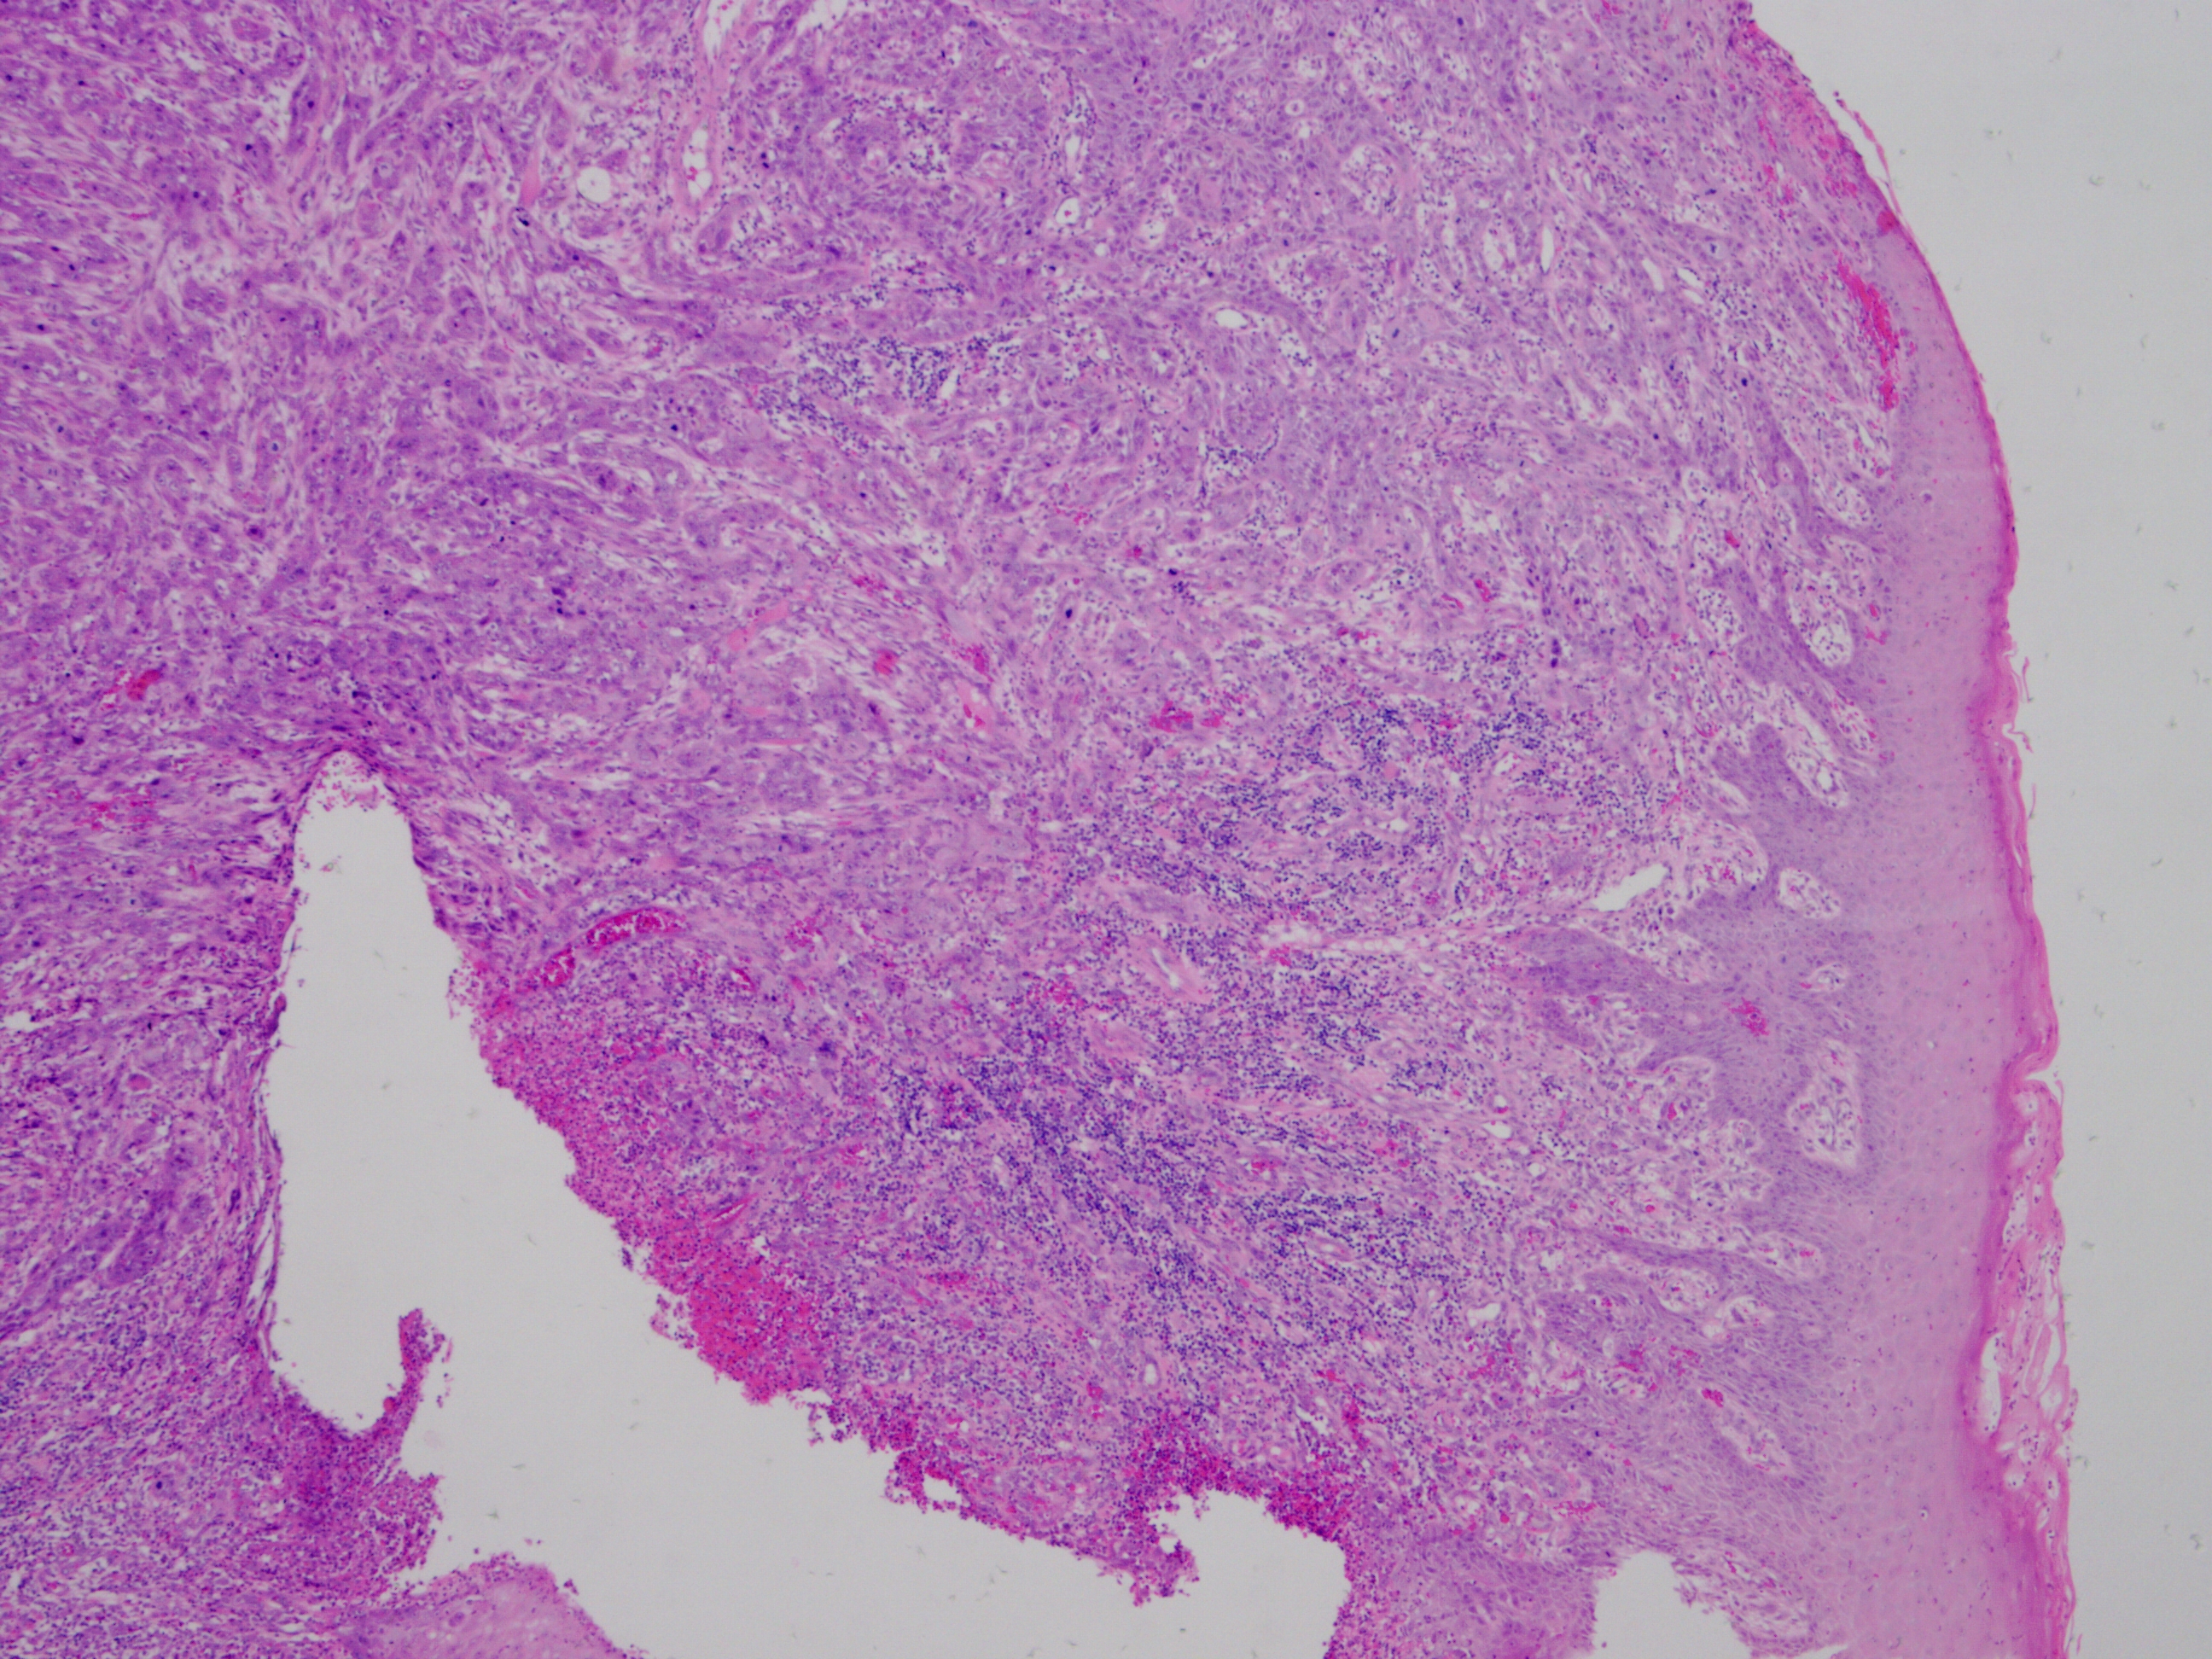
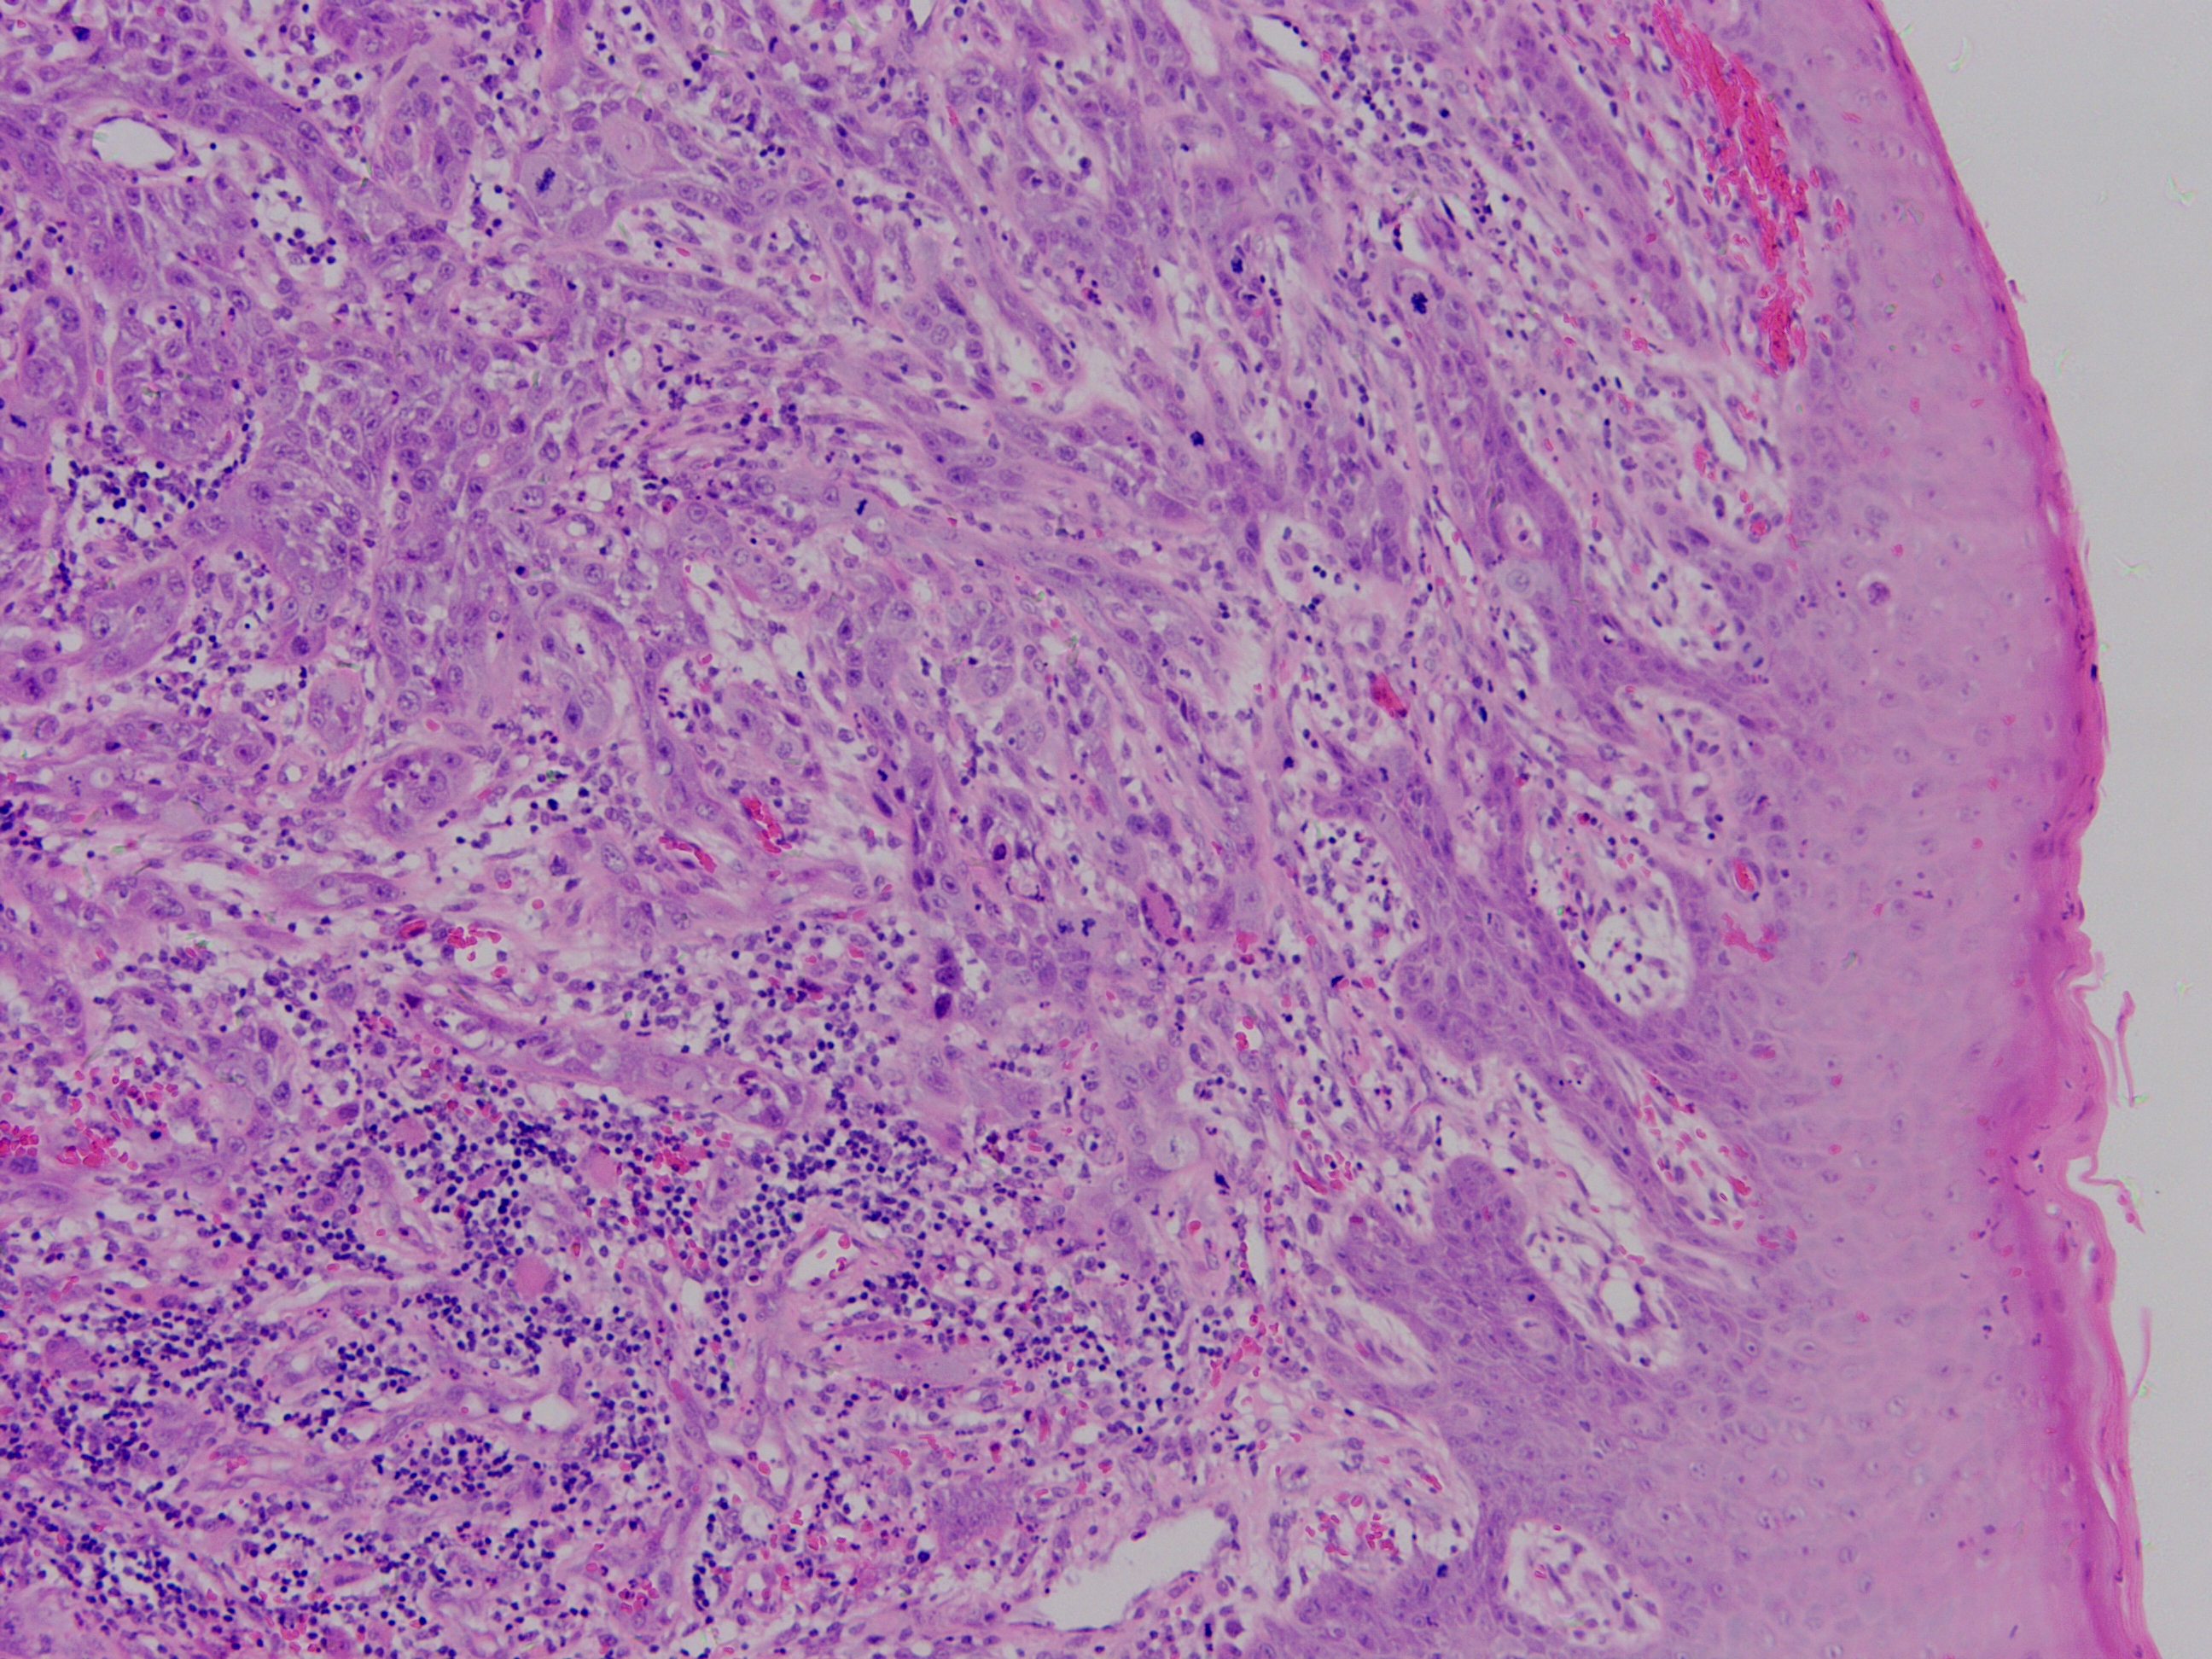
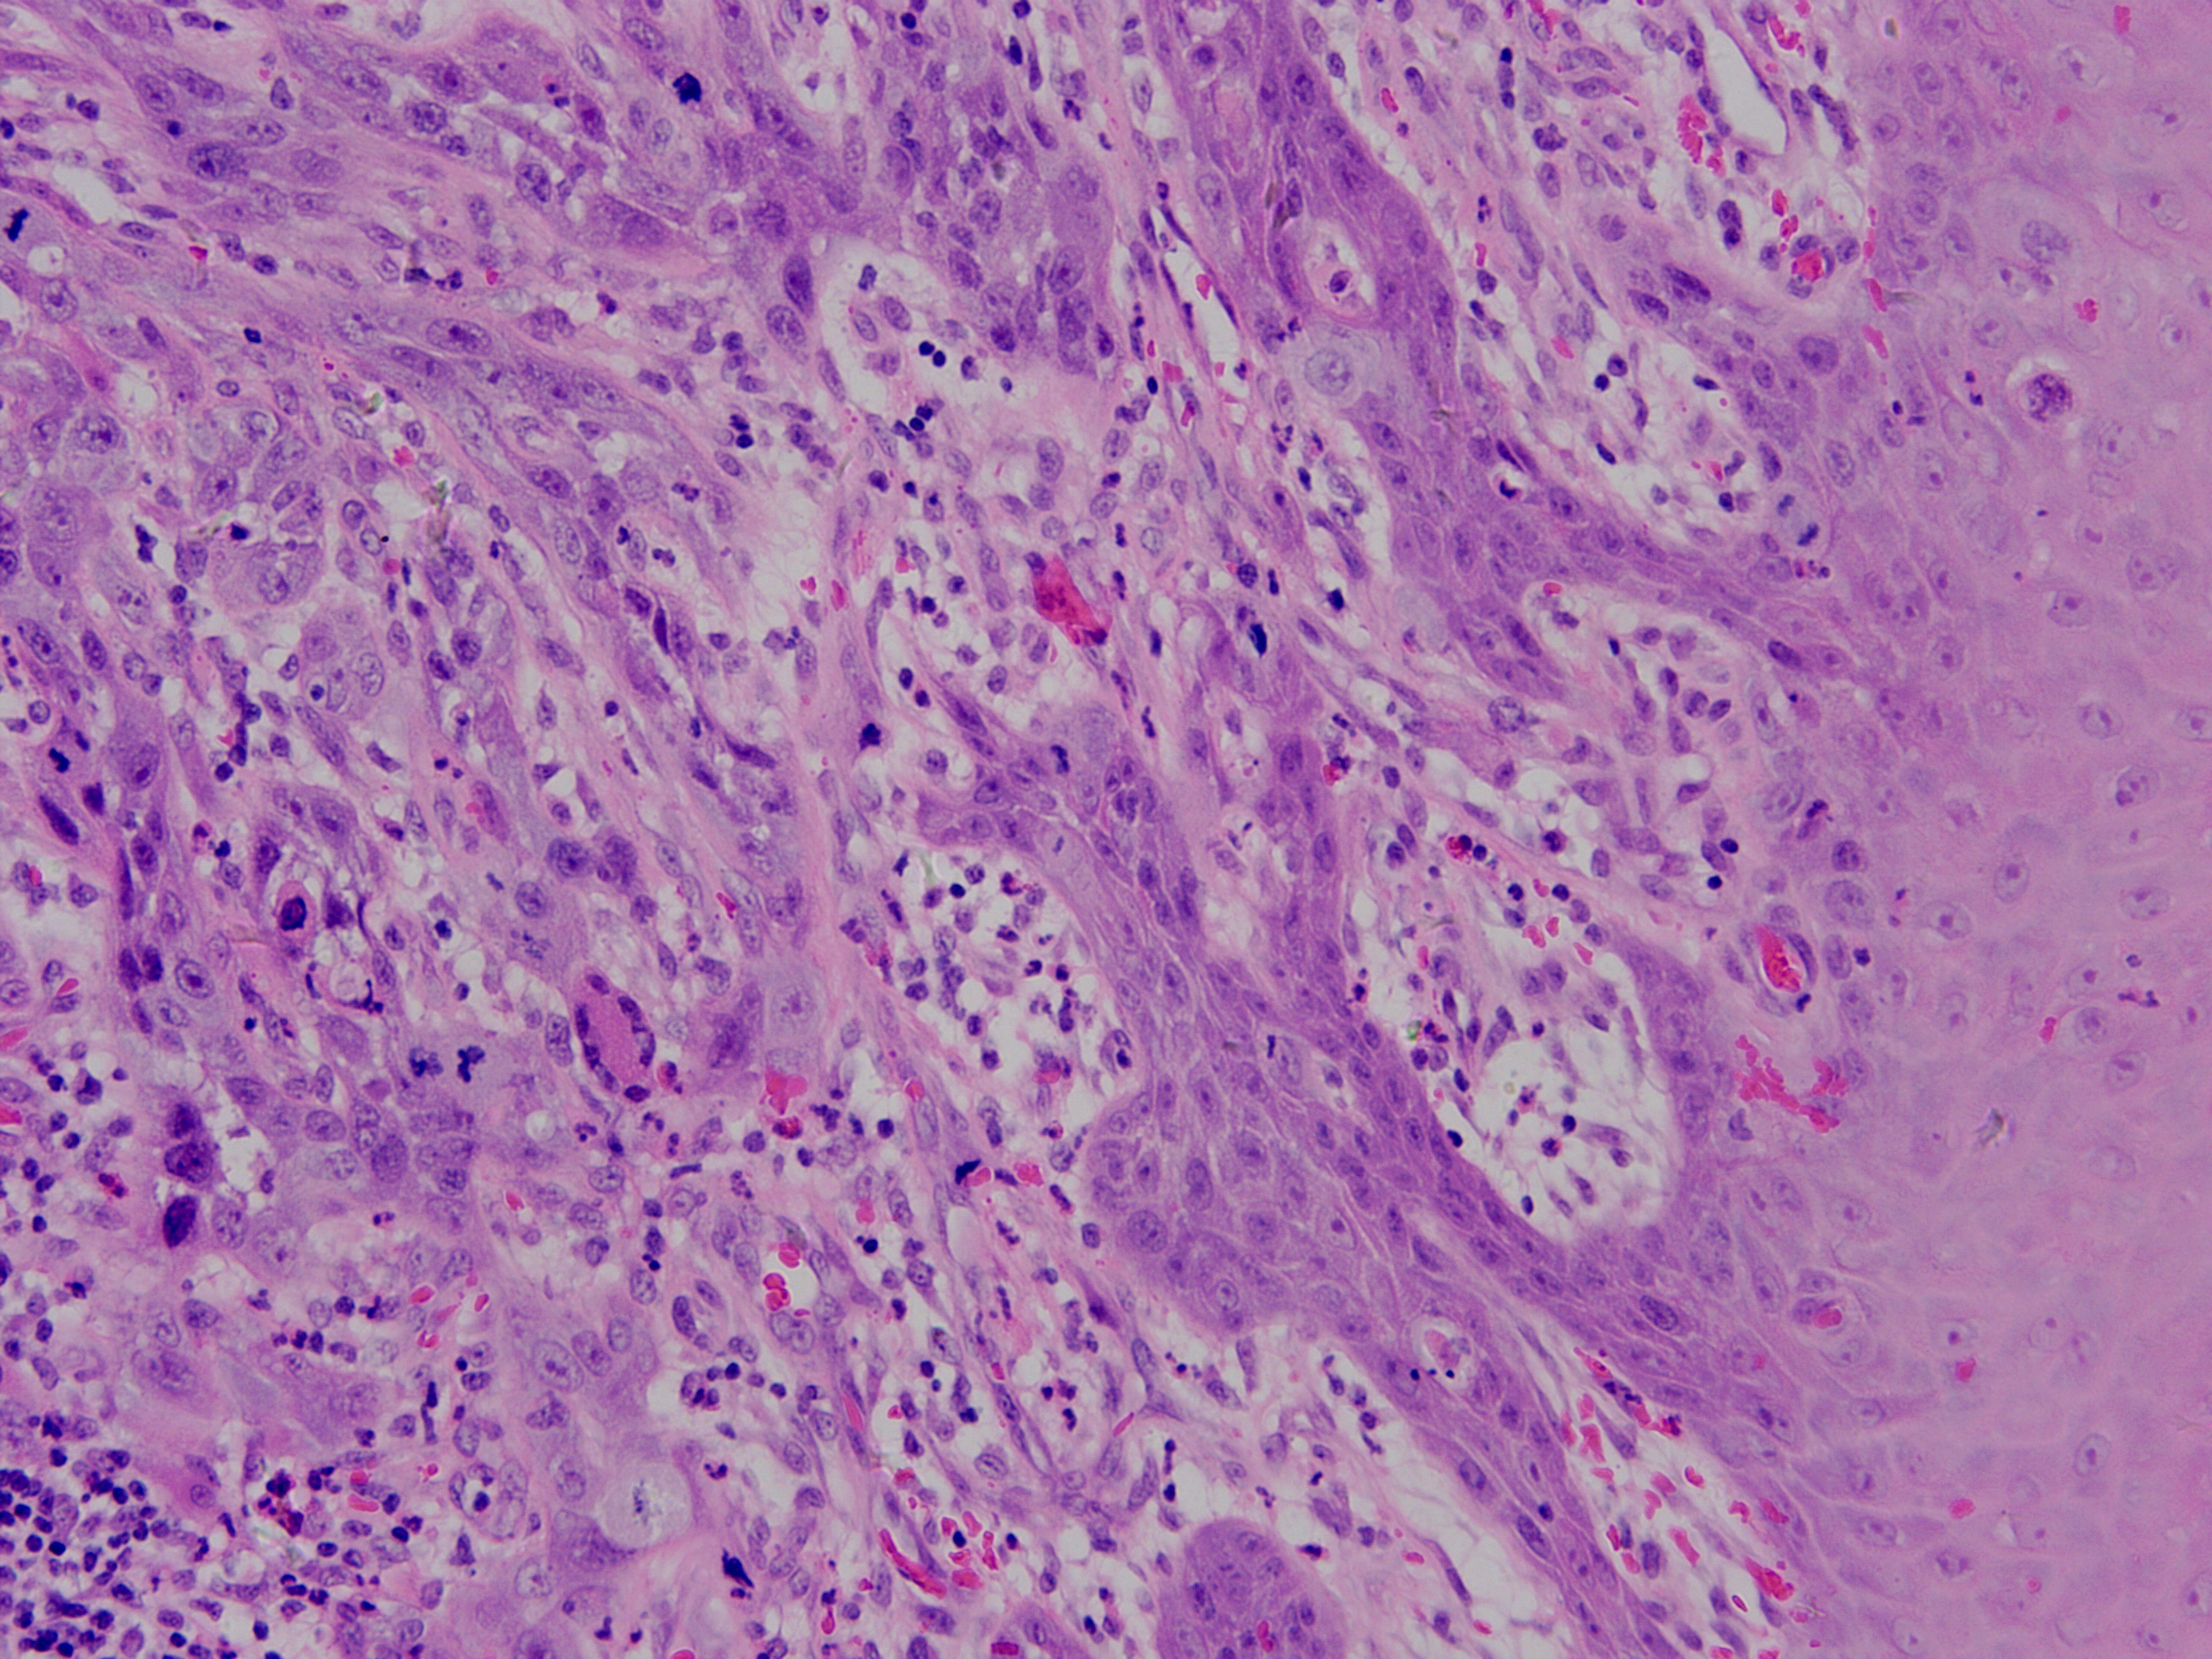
H&E section from the tongue showing the lesion using 4x, 10x and 20x objectives, in that order.
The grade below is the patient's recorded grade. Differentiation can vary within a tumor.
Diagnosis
Squamous cell carcinoma, poorly differentiated.